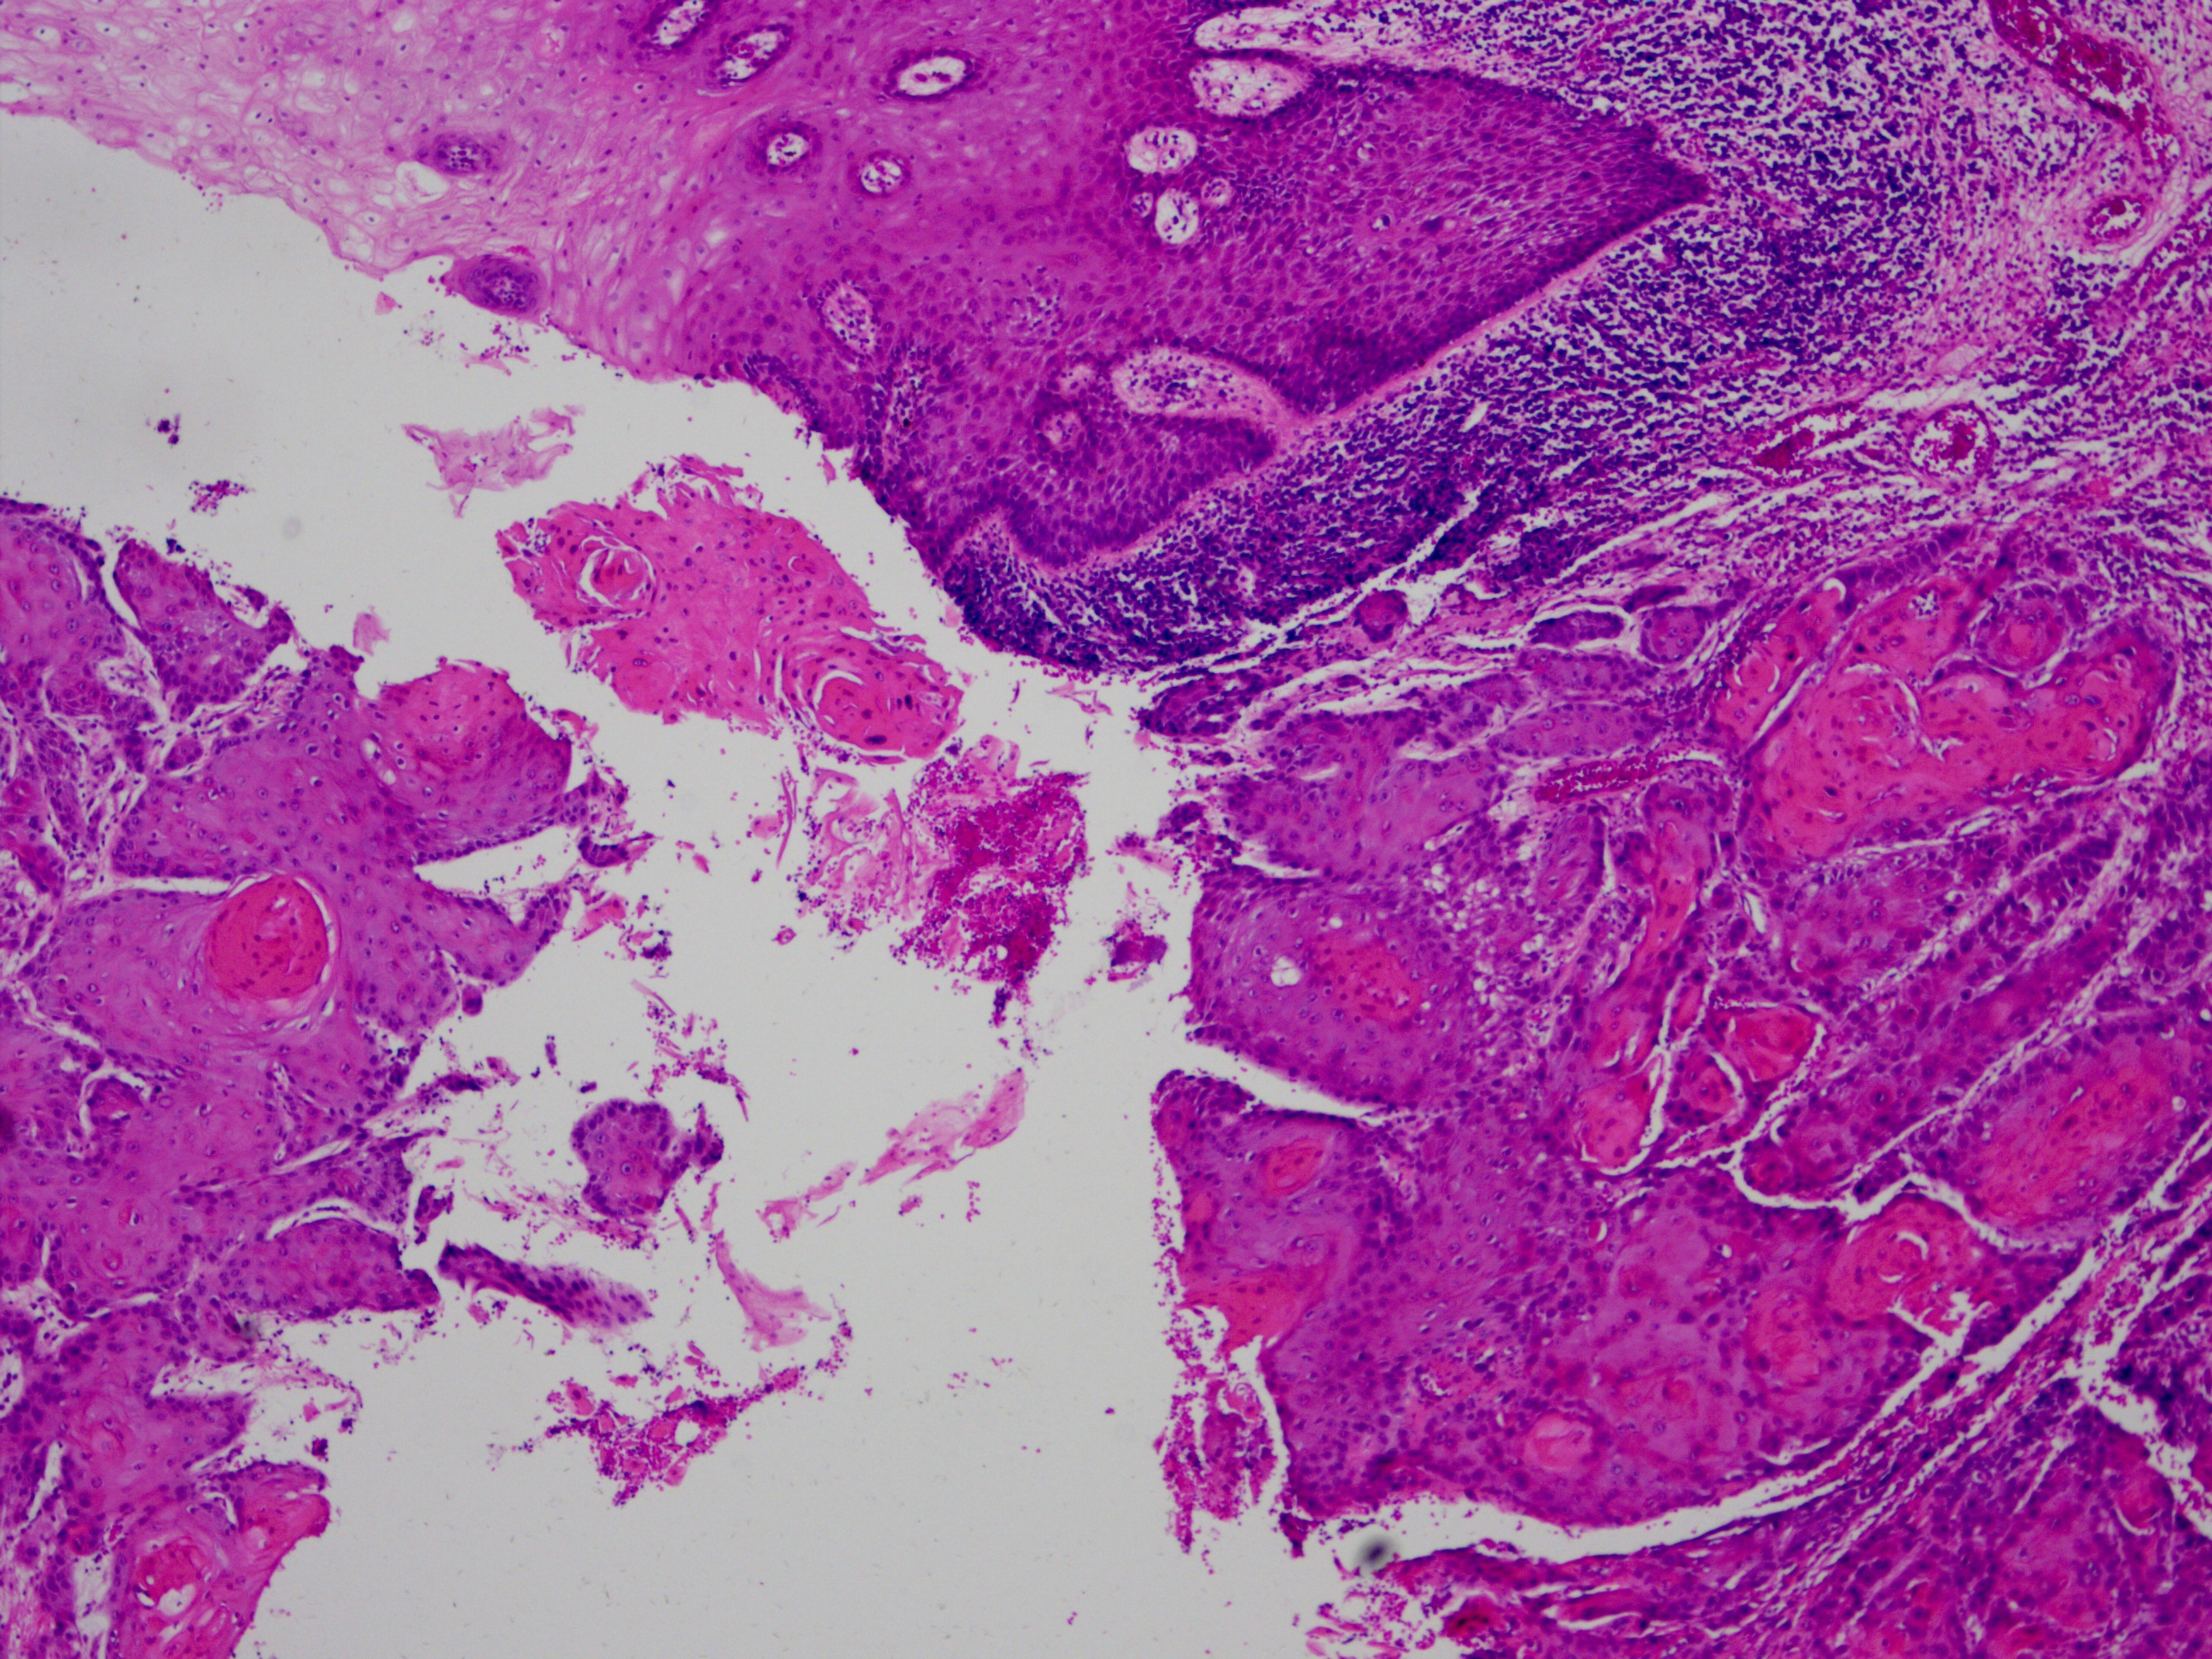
Image 1: H&E stain, original magnification ×40.
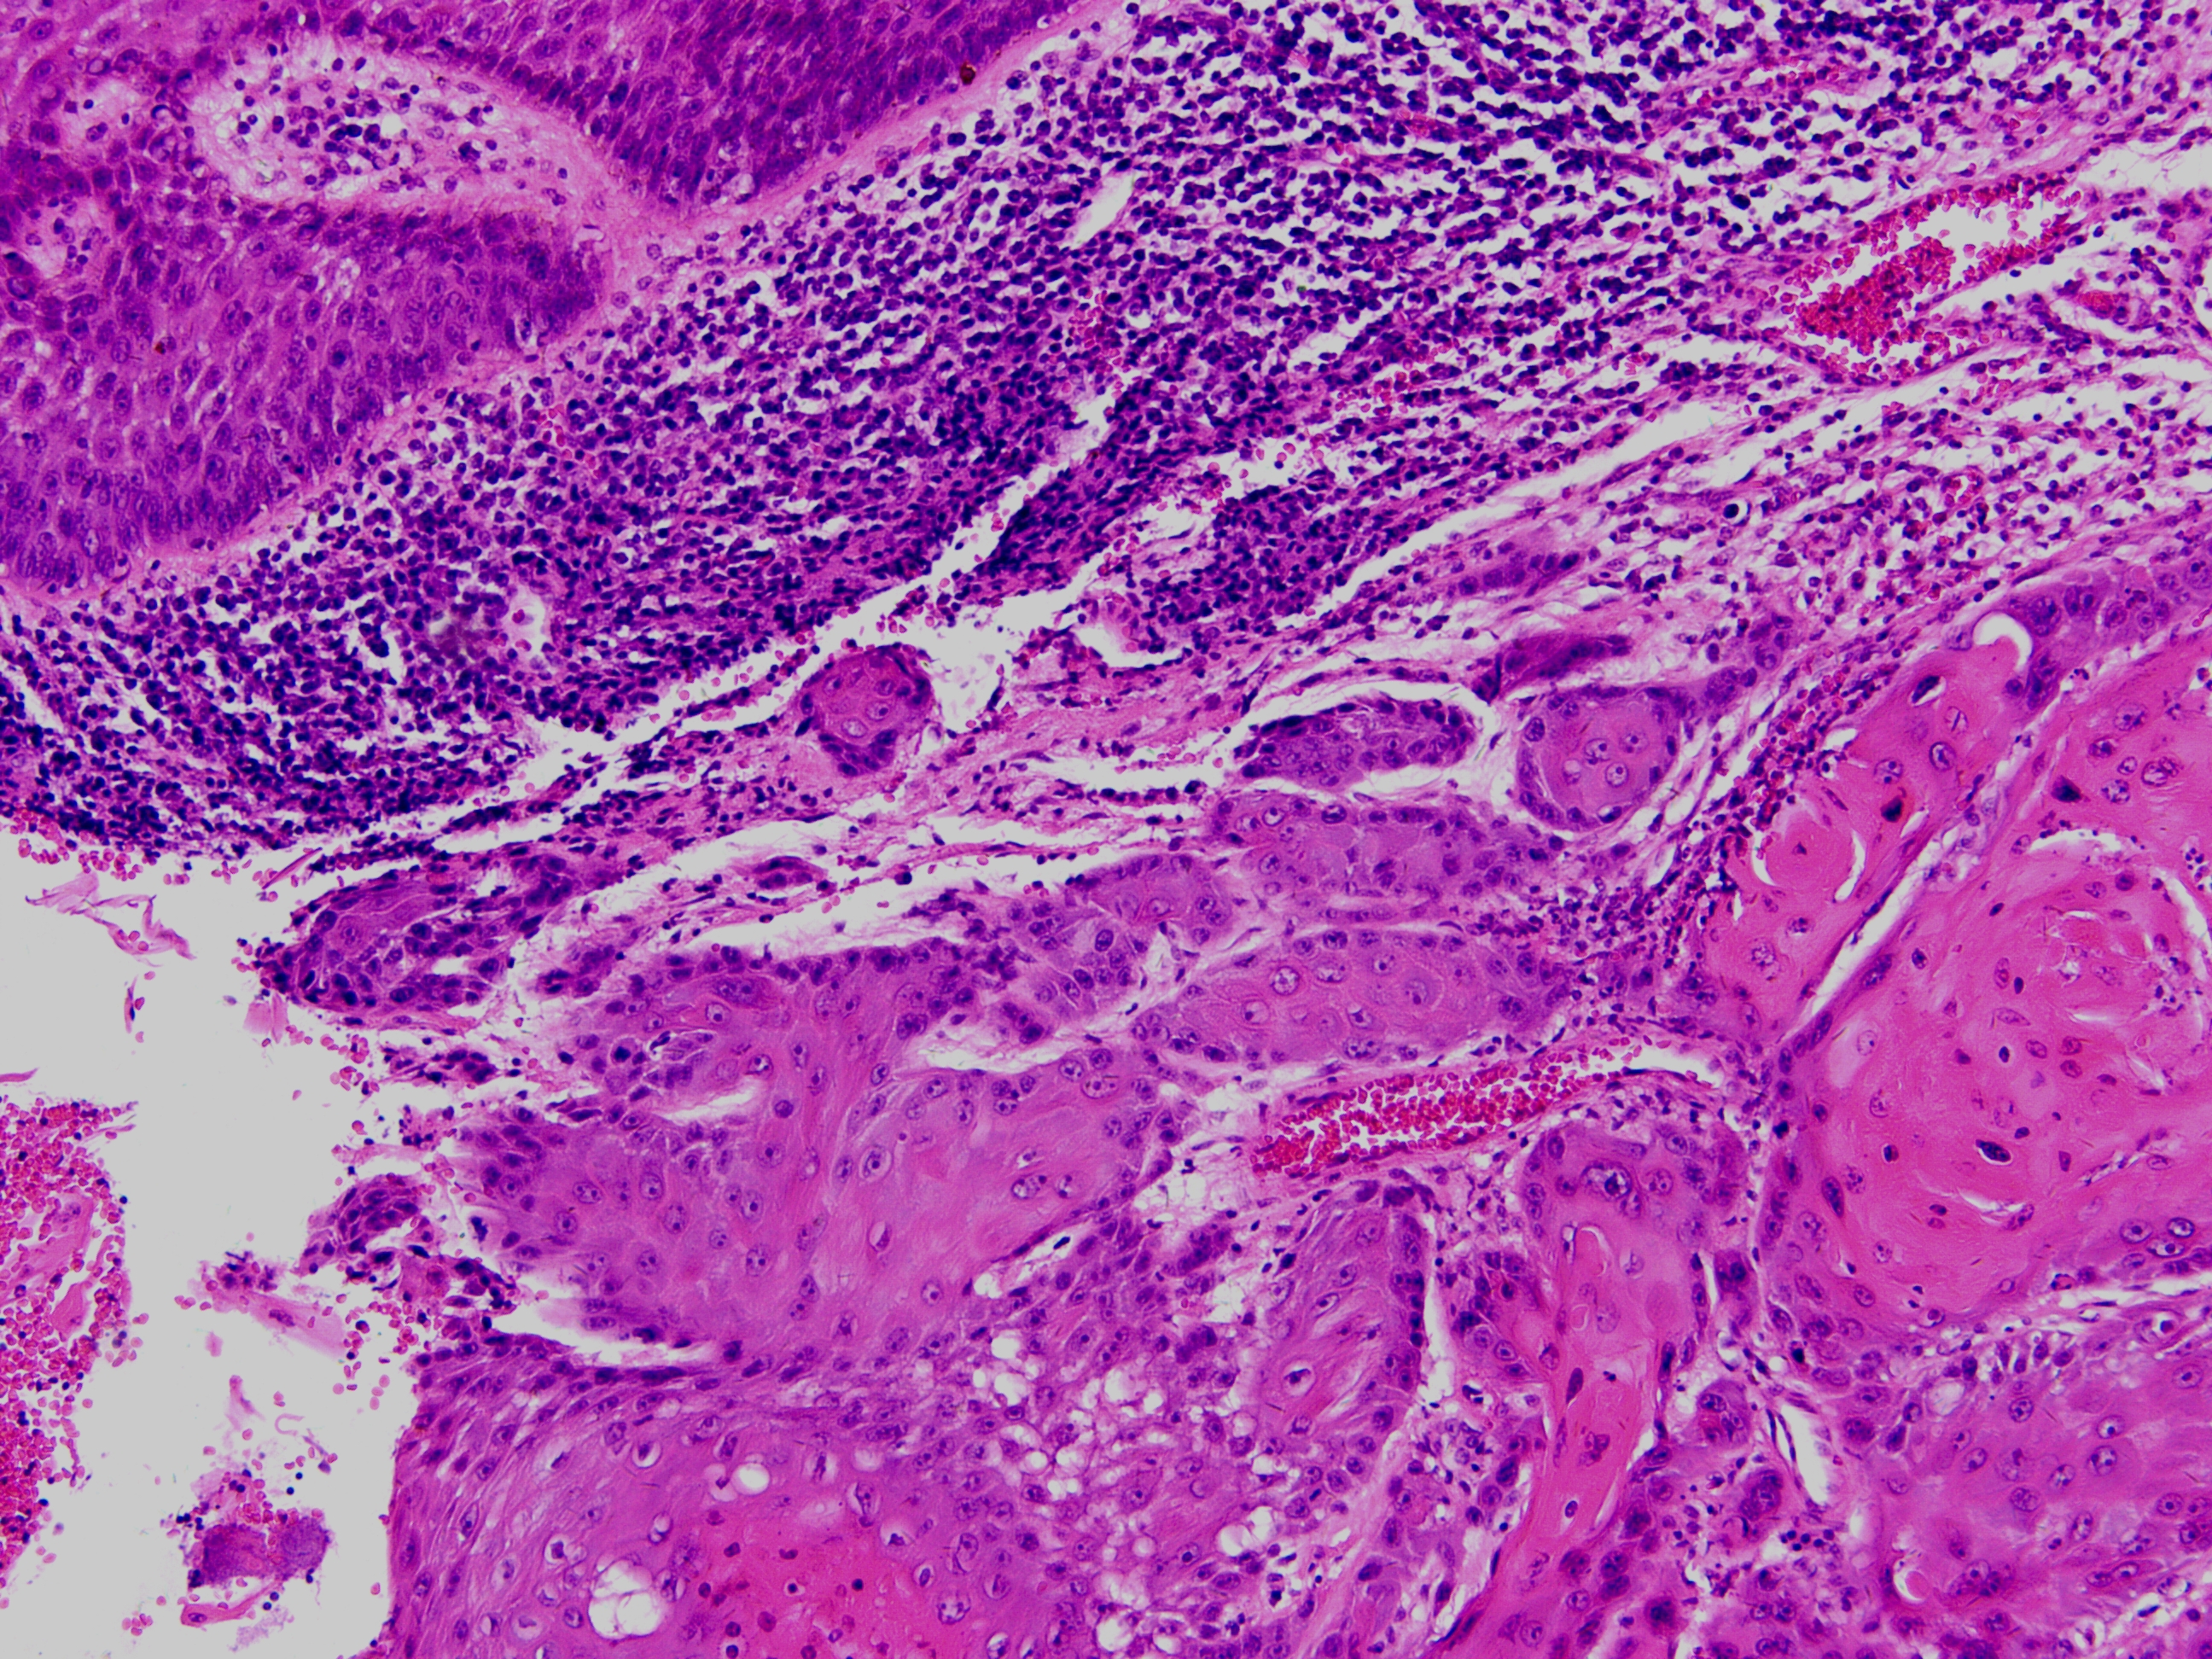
Image 2: H&E stain, original magnification ×100.
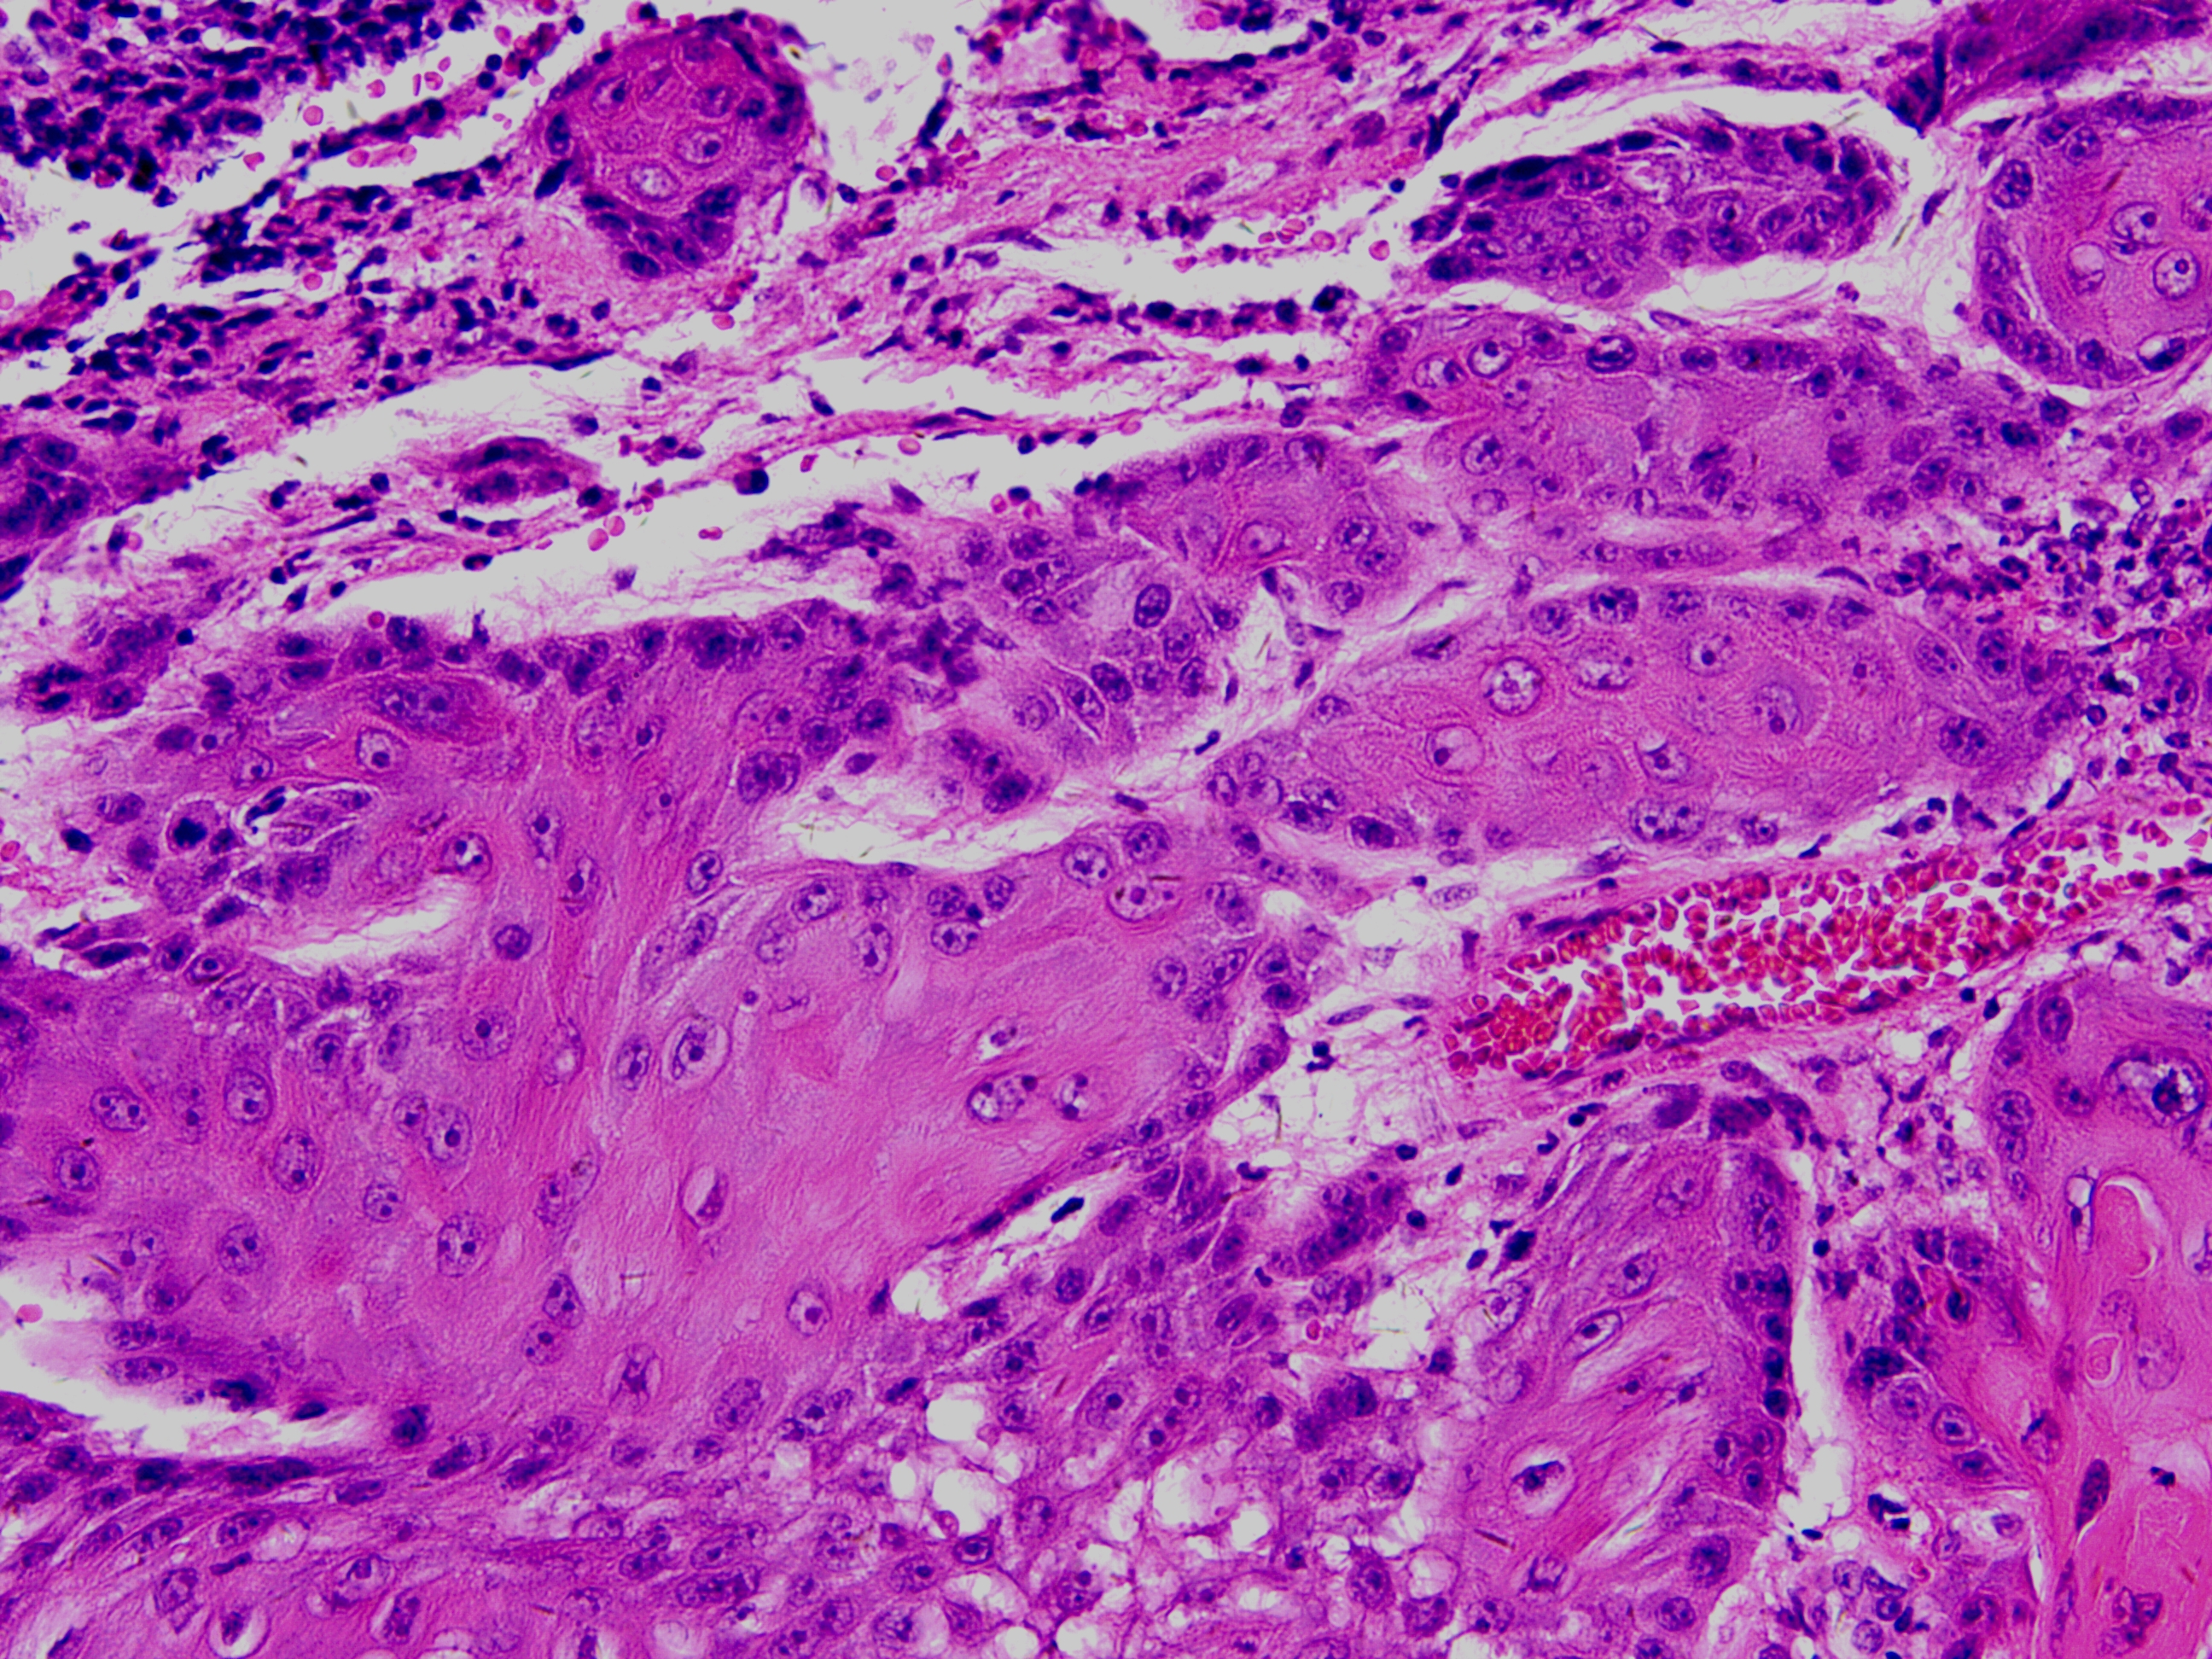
Image 3: H&E stain, original magnification ×200.
Hematoxylin and eosin section from the oropharynx or palate, with the lesion photographed through the microscope.
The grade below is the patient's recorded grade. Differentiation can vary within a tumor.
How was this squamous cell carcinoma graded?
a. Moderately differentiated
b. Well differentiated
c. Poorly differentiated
Answer: a. Moderately differentiated.